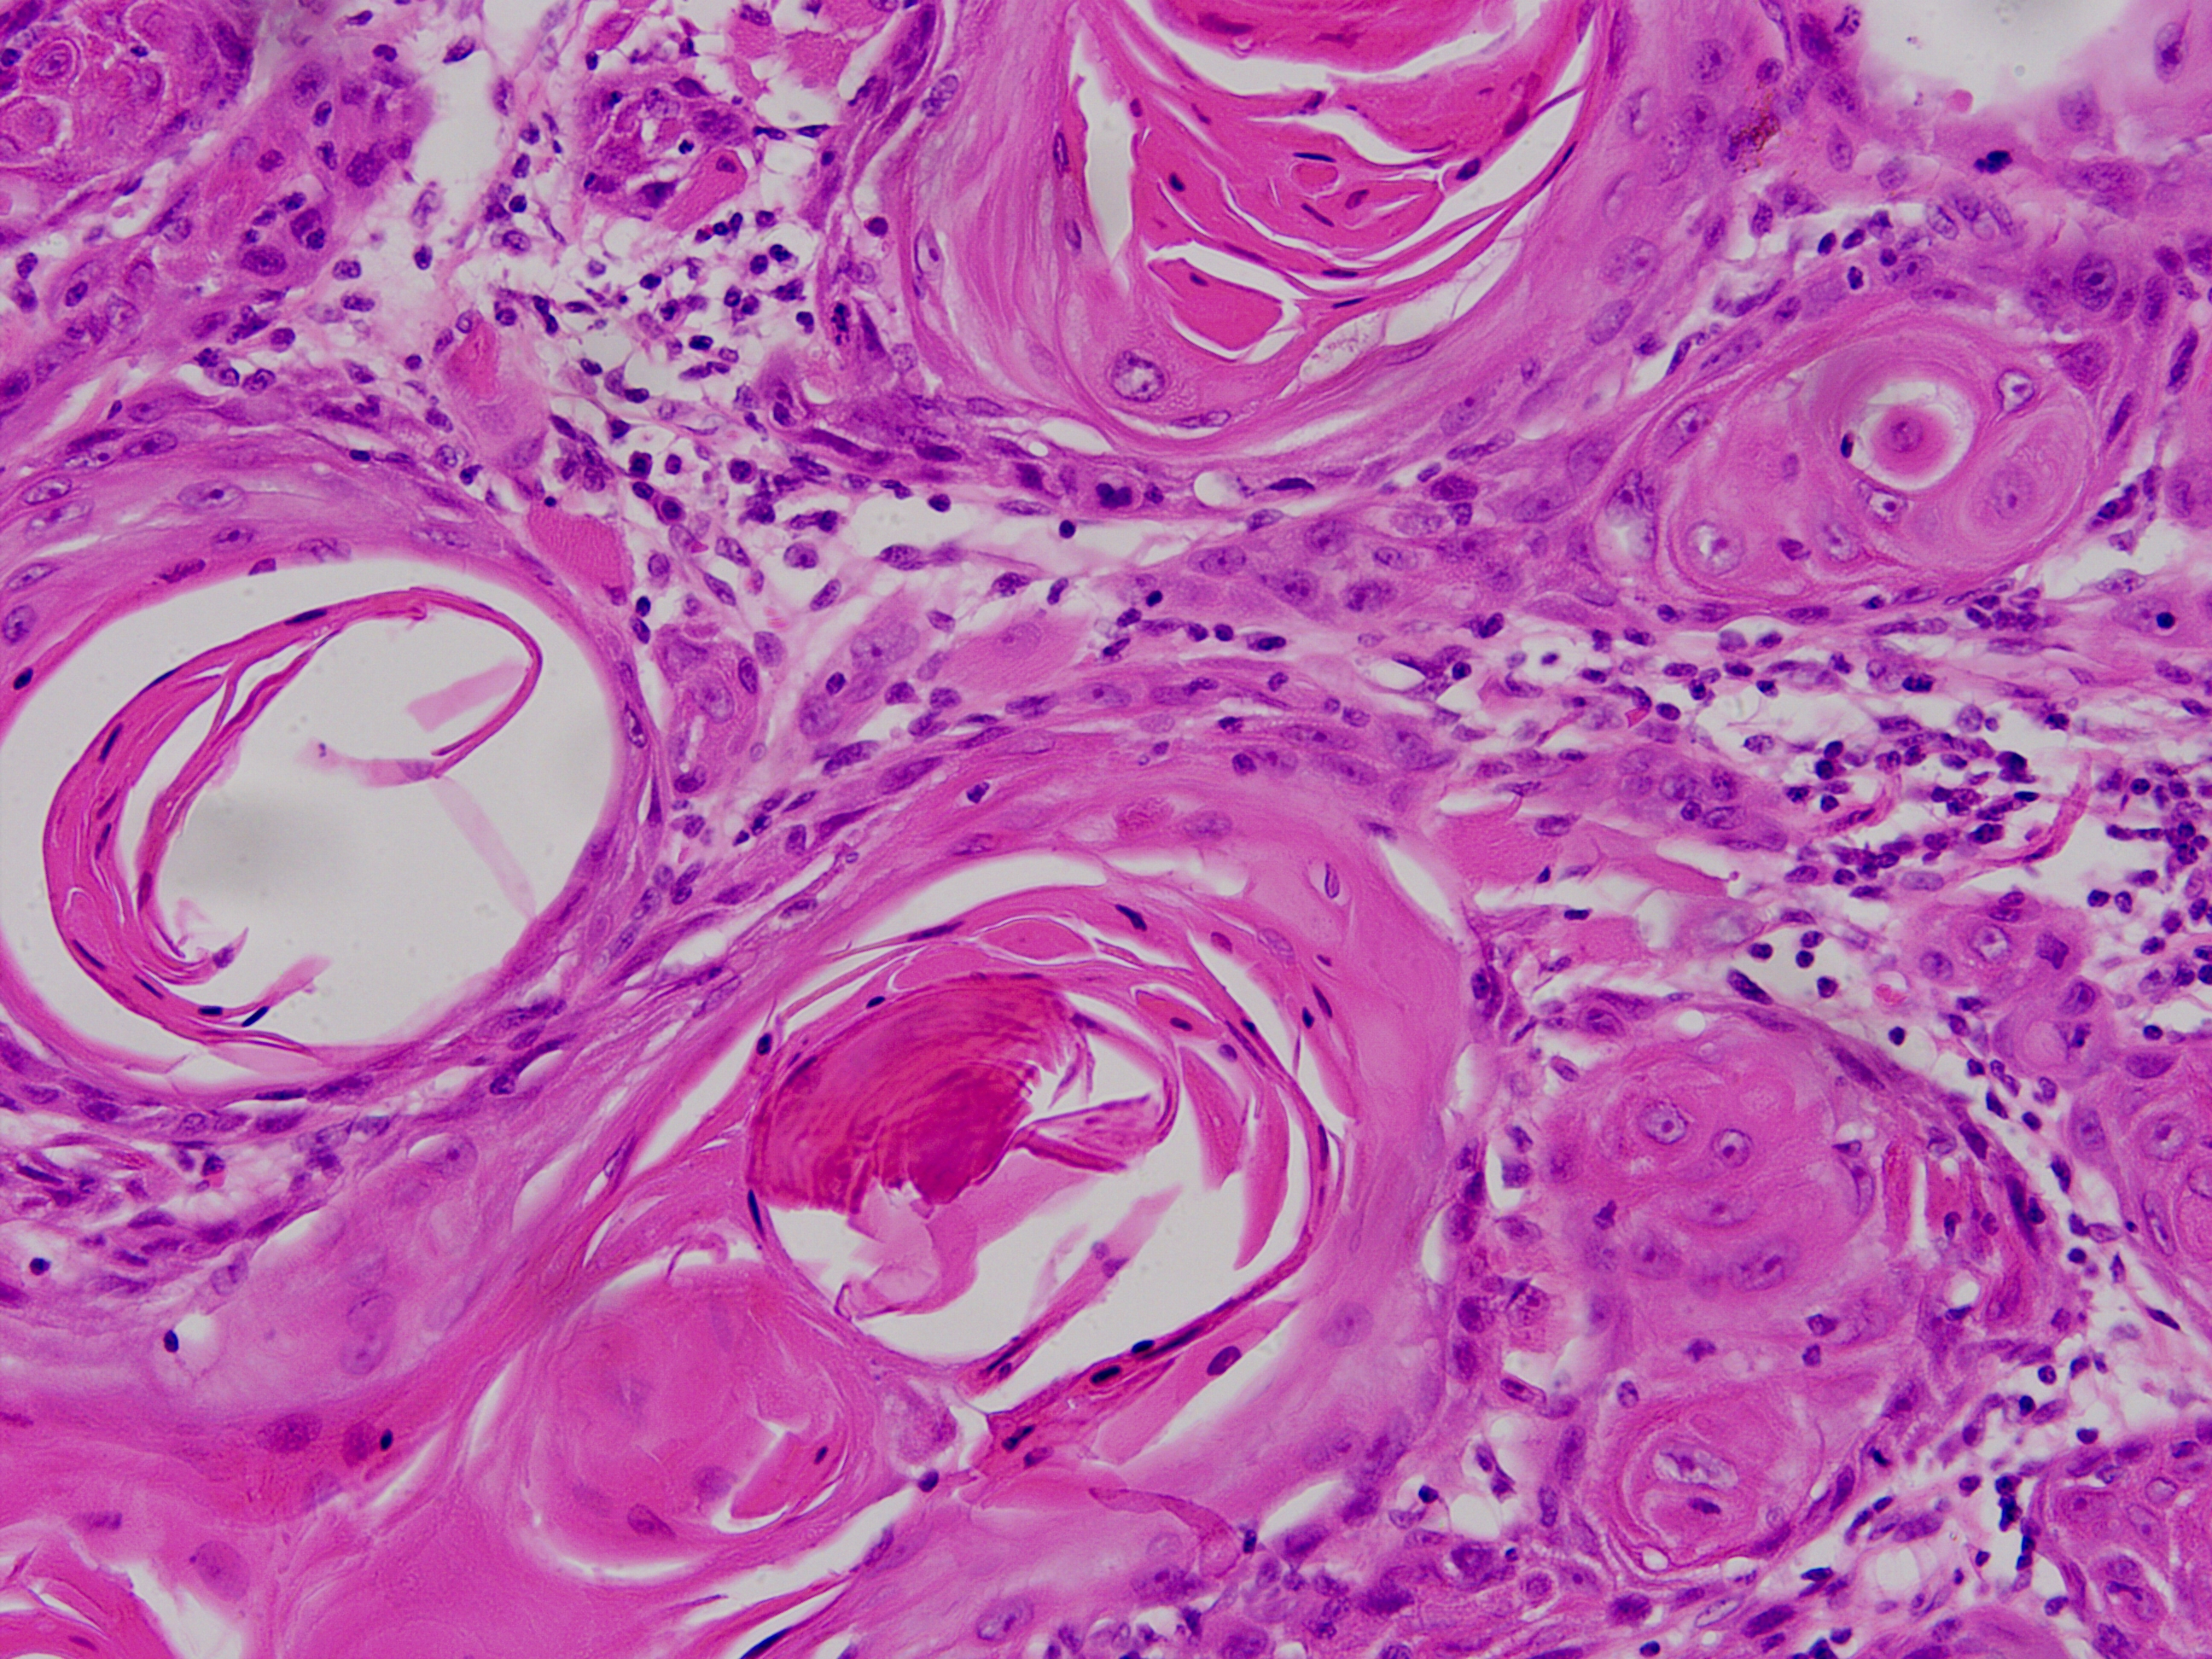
Figure 1. H&E, 20x objective.
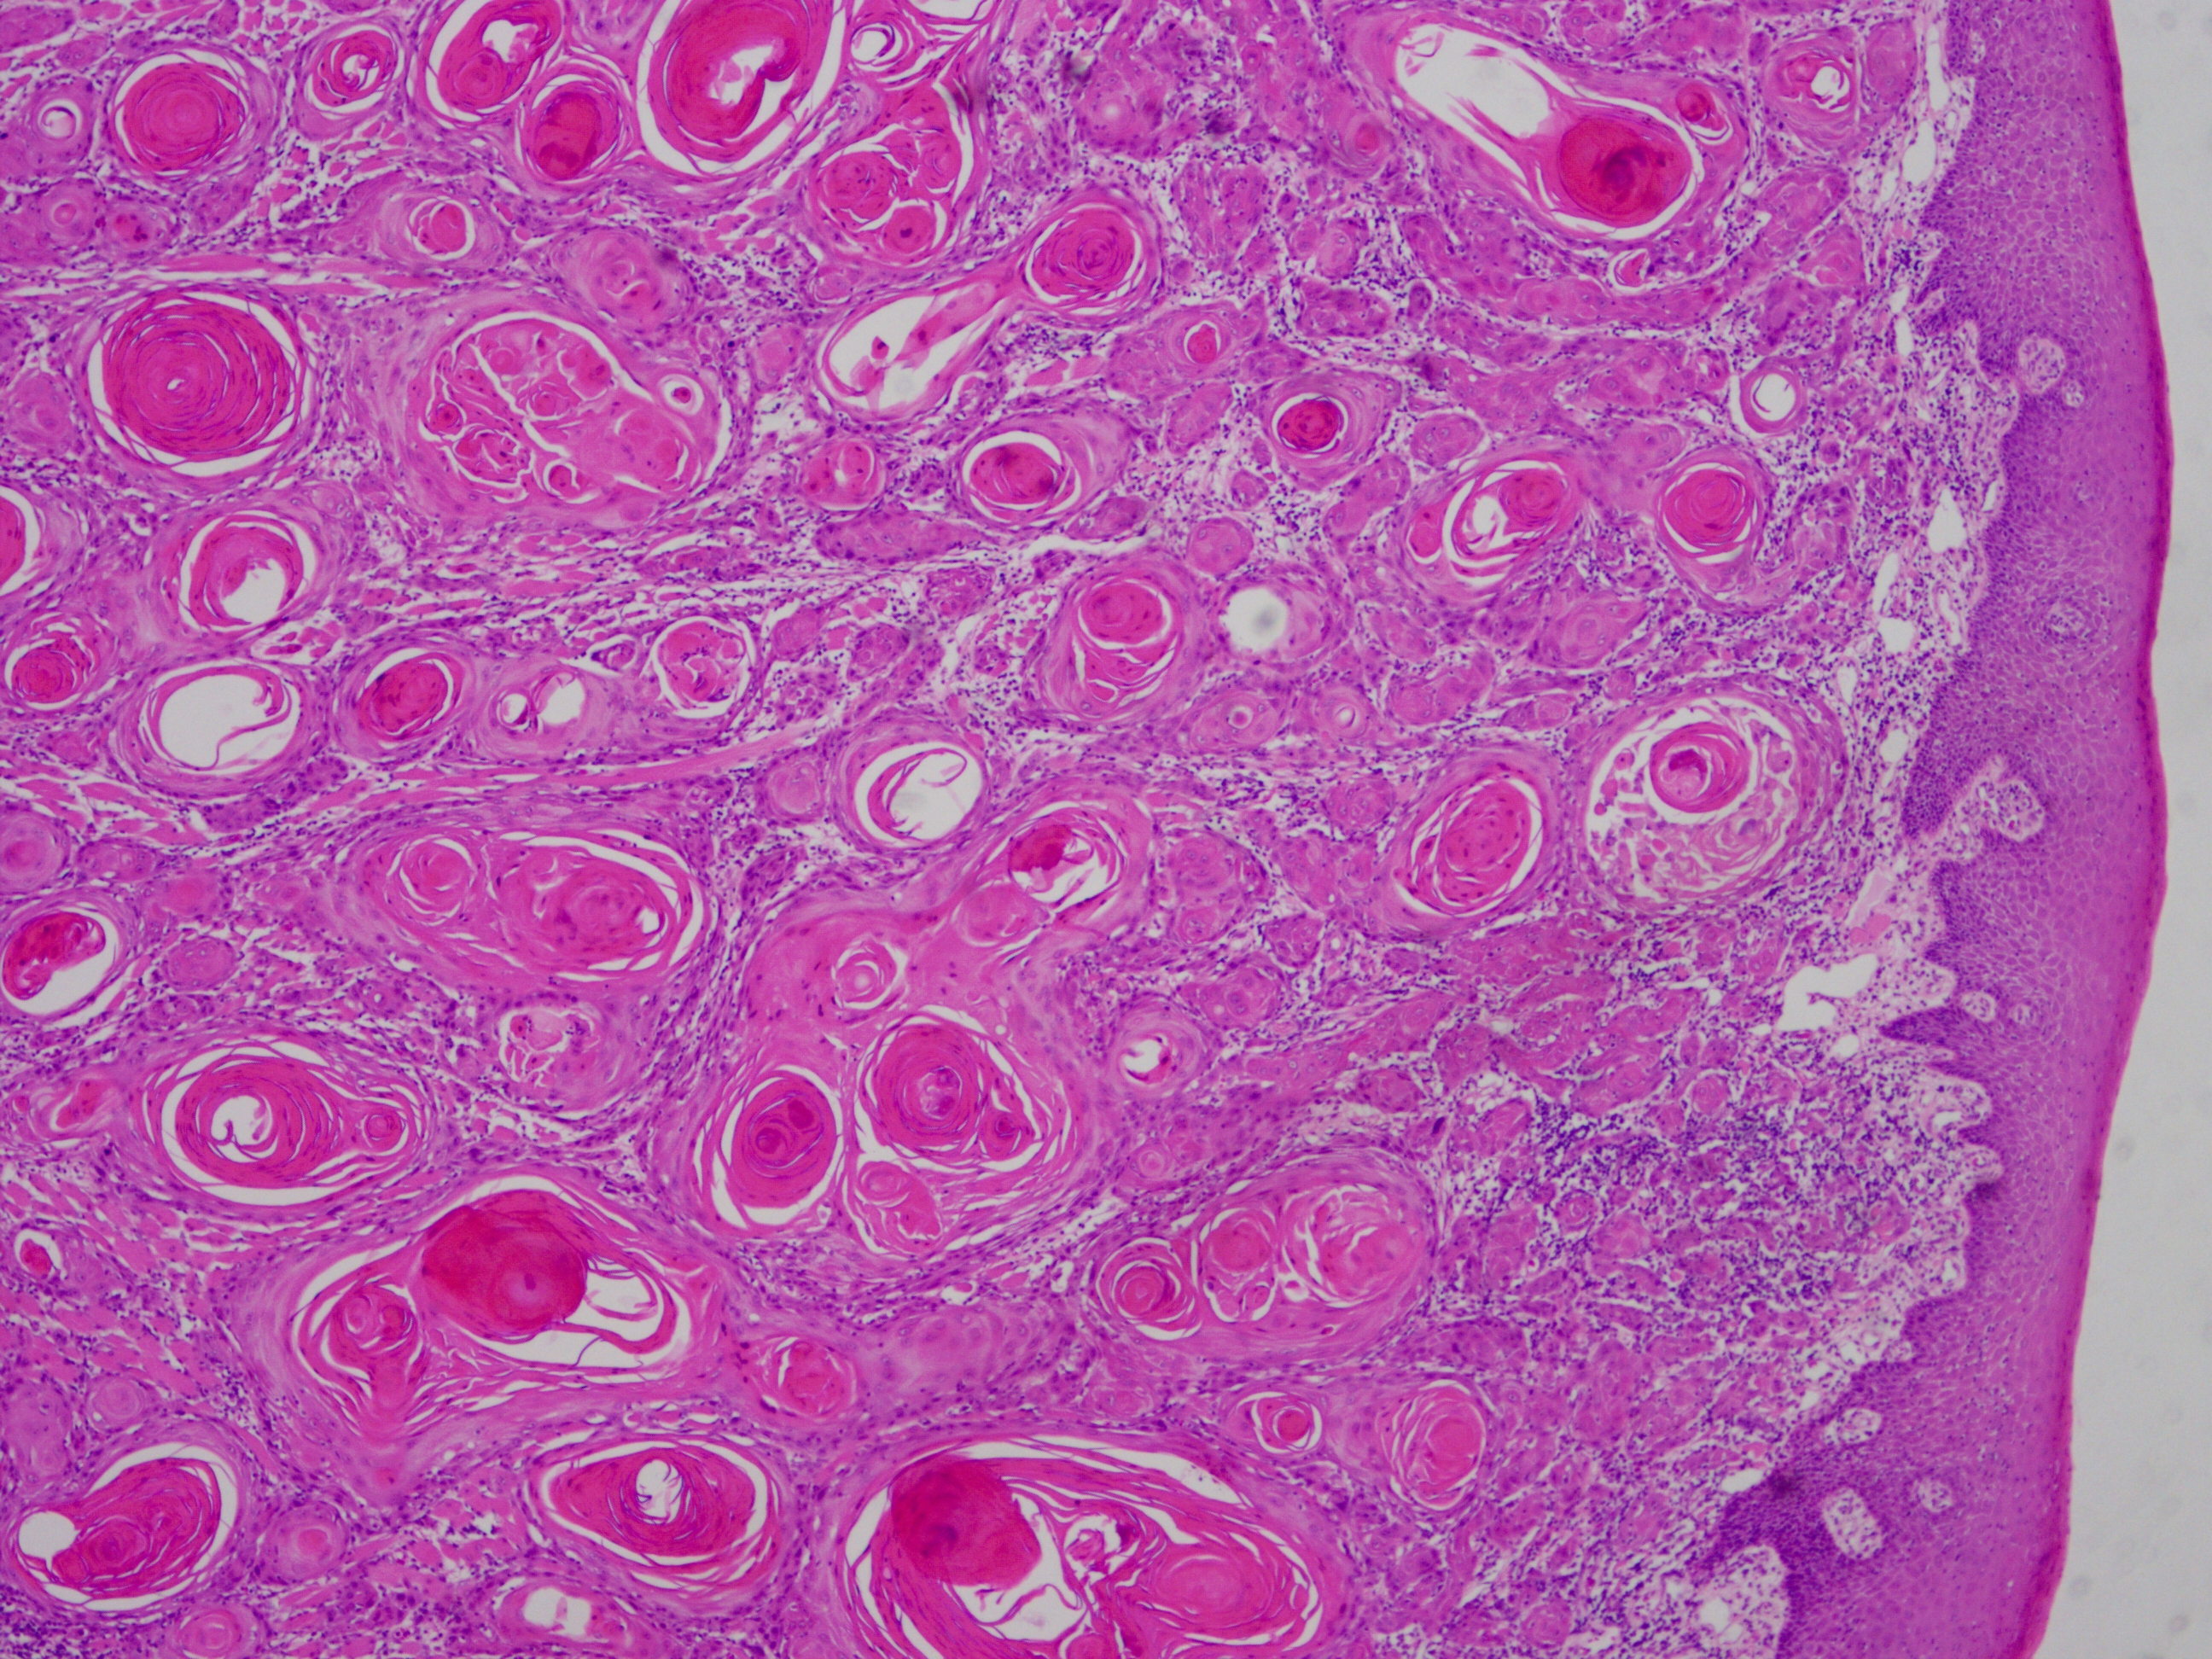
Figure 2. H&E, 4x objective.
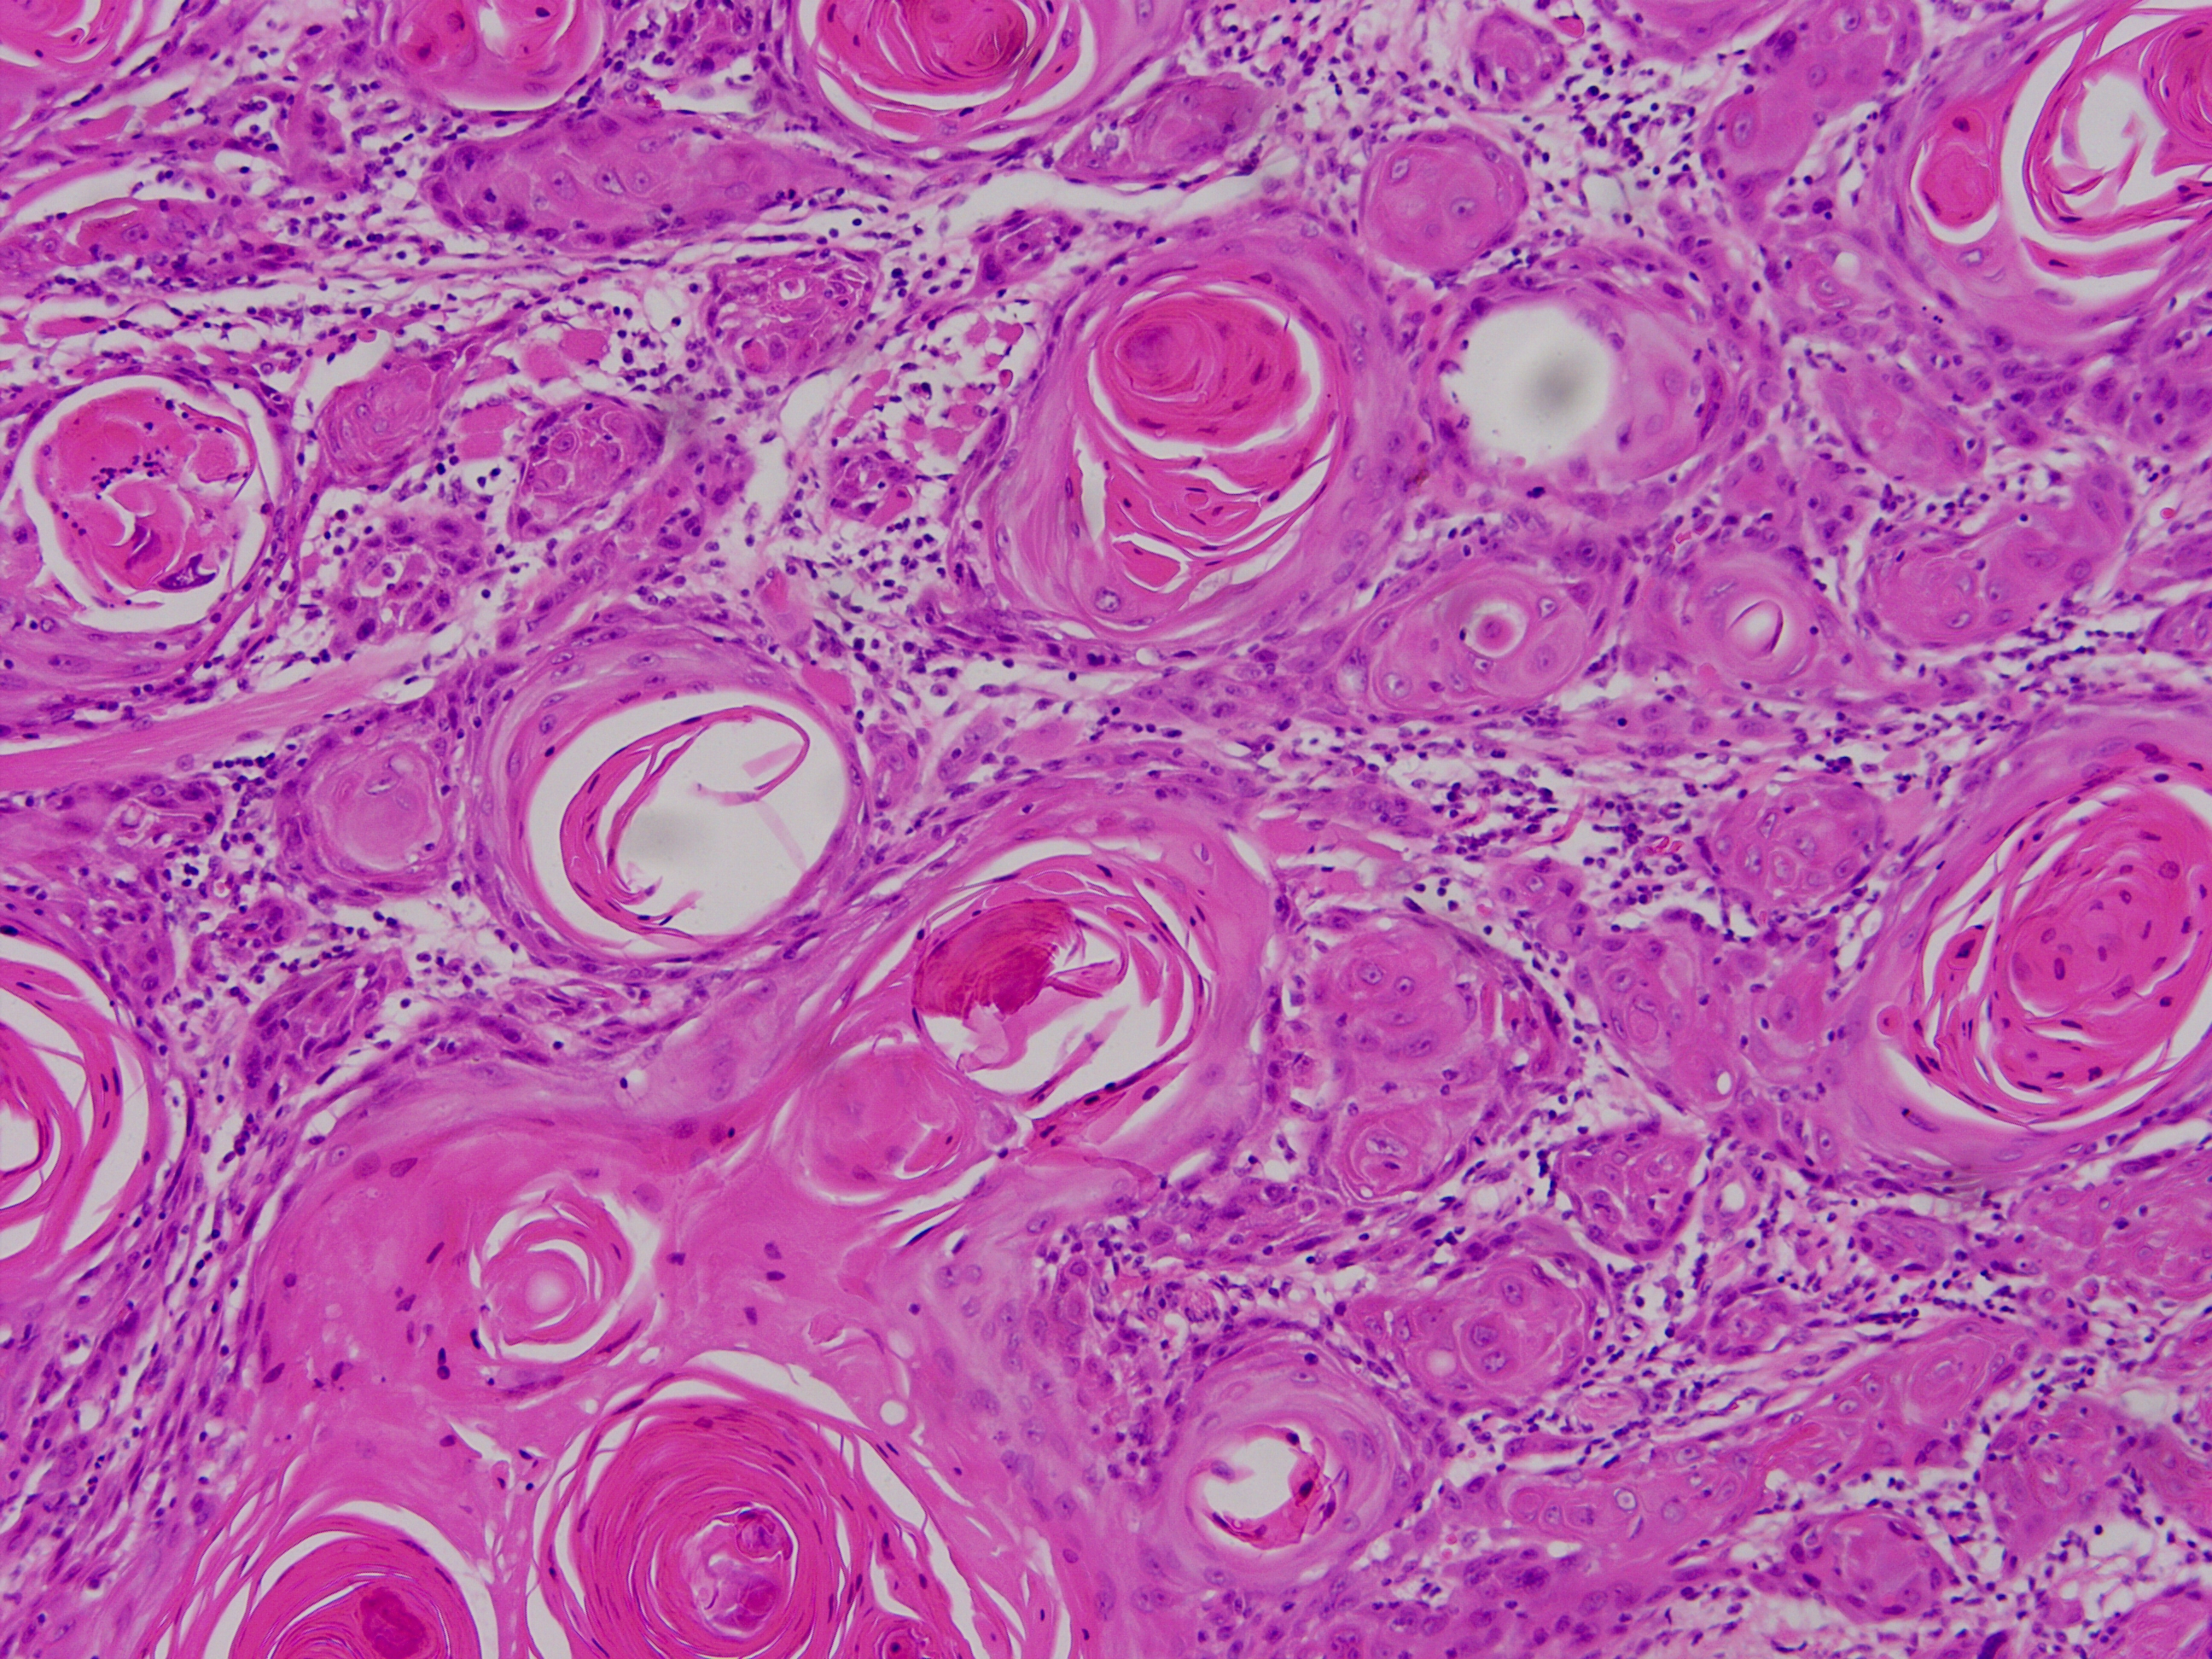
Figure 3. H&E, 10x objective.
H&E-stained tissue from a patient who had surgery for a lesion of the tongue. The photos show the tumor.
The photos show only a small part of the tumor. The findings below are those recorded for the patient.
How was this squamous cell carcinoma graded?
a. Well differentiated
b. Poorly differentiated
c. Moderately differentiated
Moderately differentiated (option c).
The record notes perineural invasion (PNI) and regional lymph node metastasis. The record shows no intravascular tumor emboli. The surgical margin was recorded as negative.